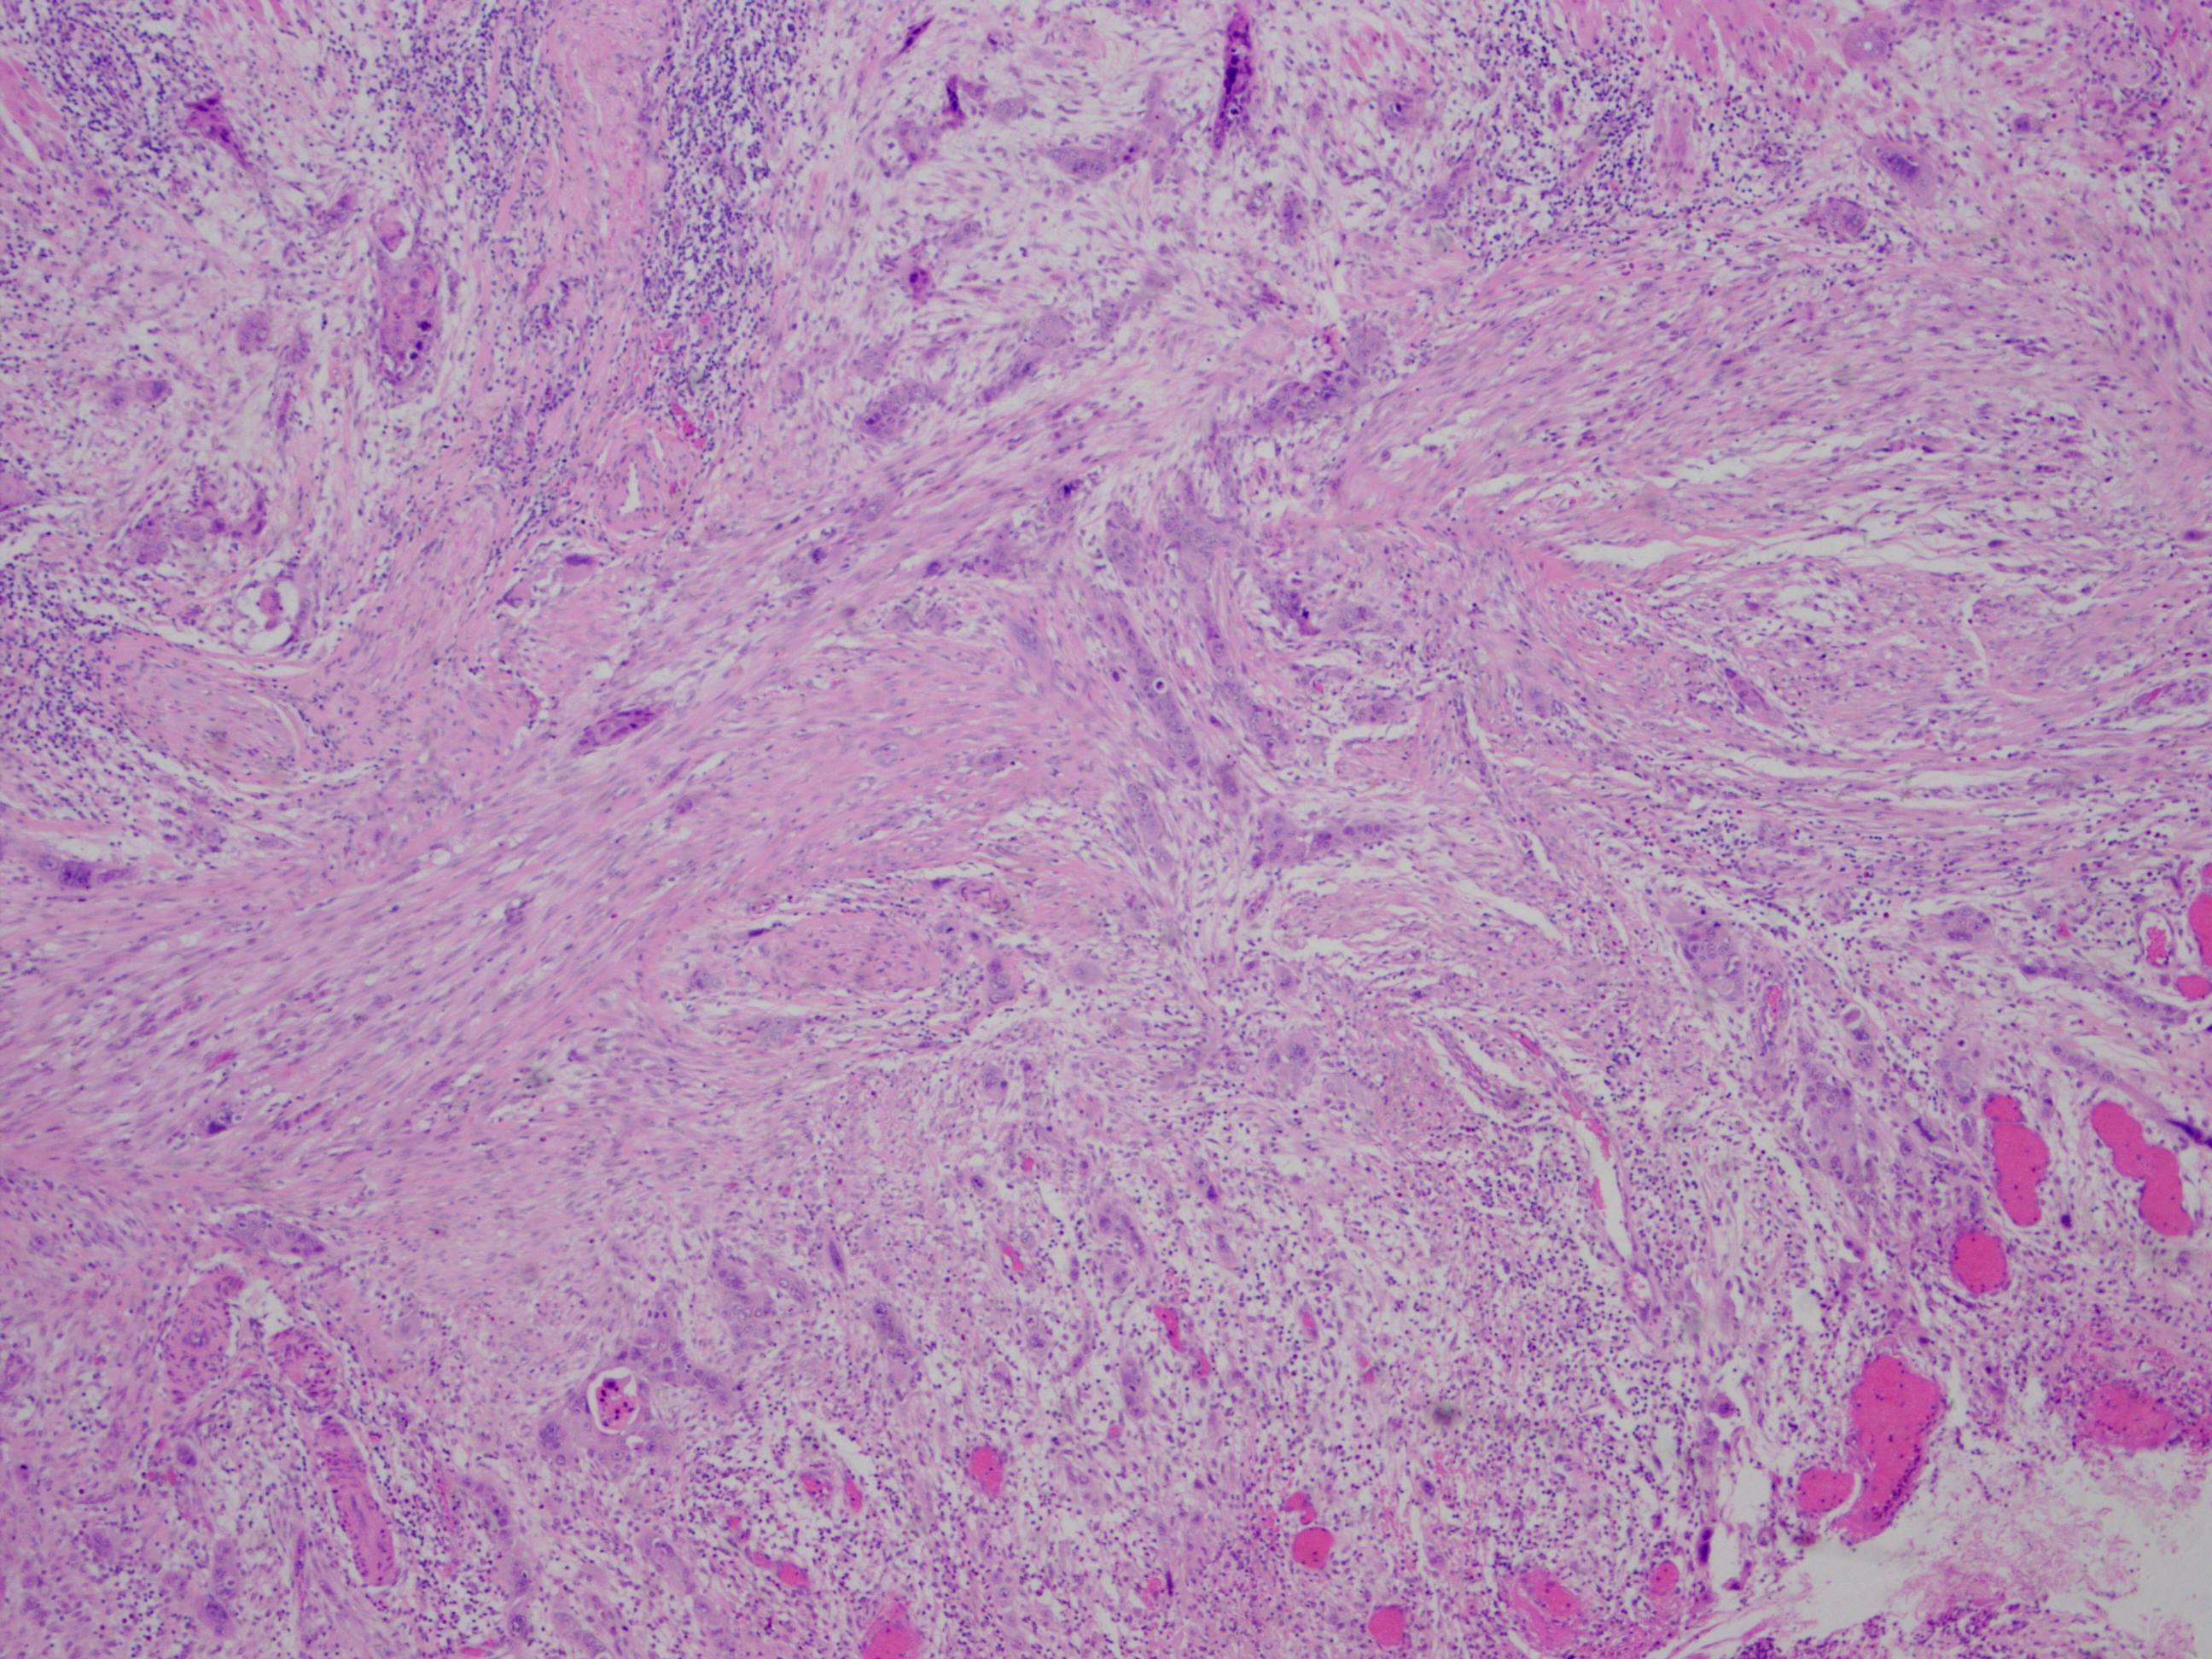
Image 1: H&E stain, 4x objective.
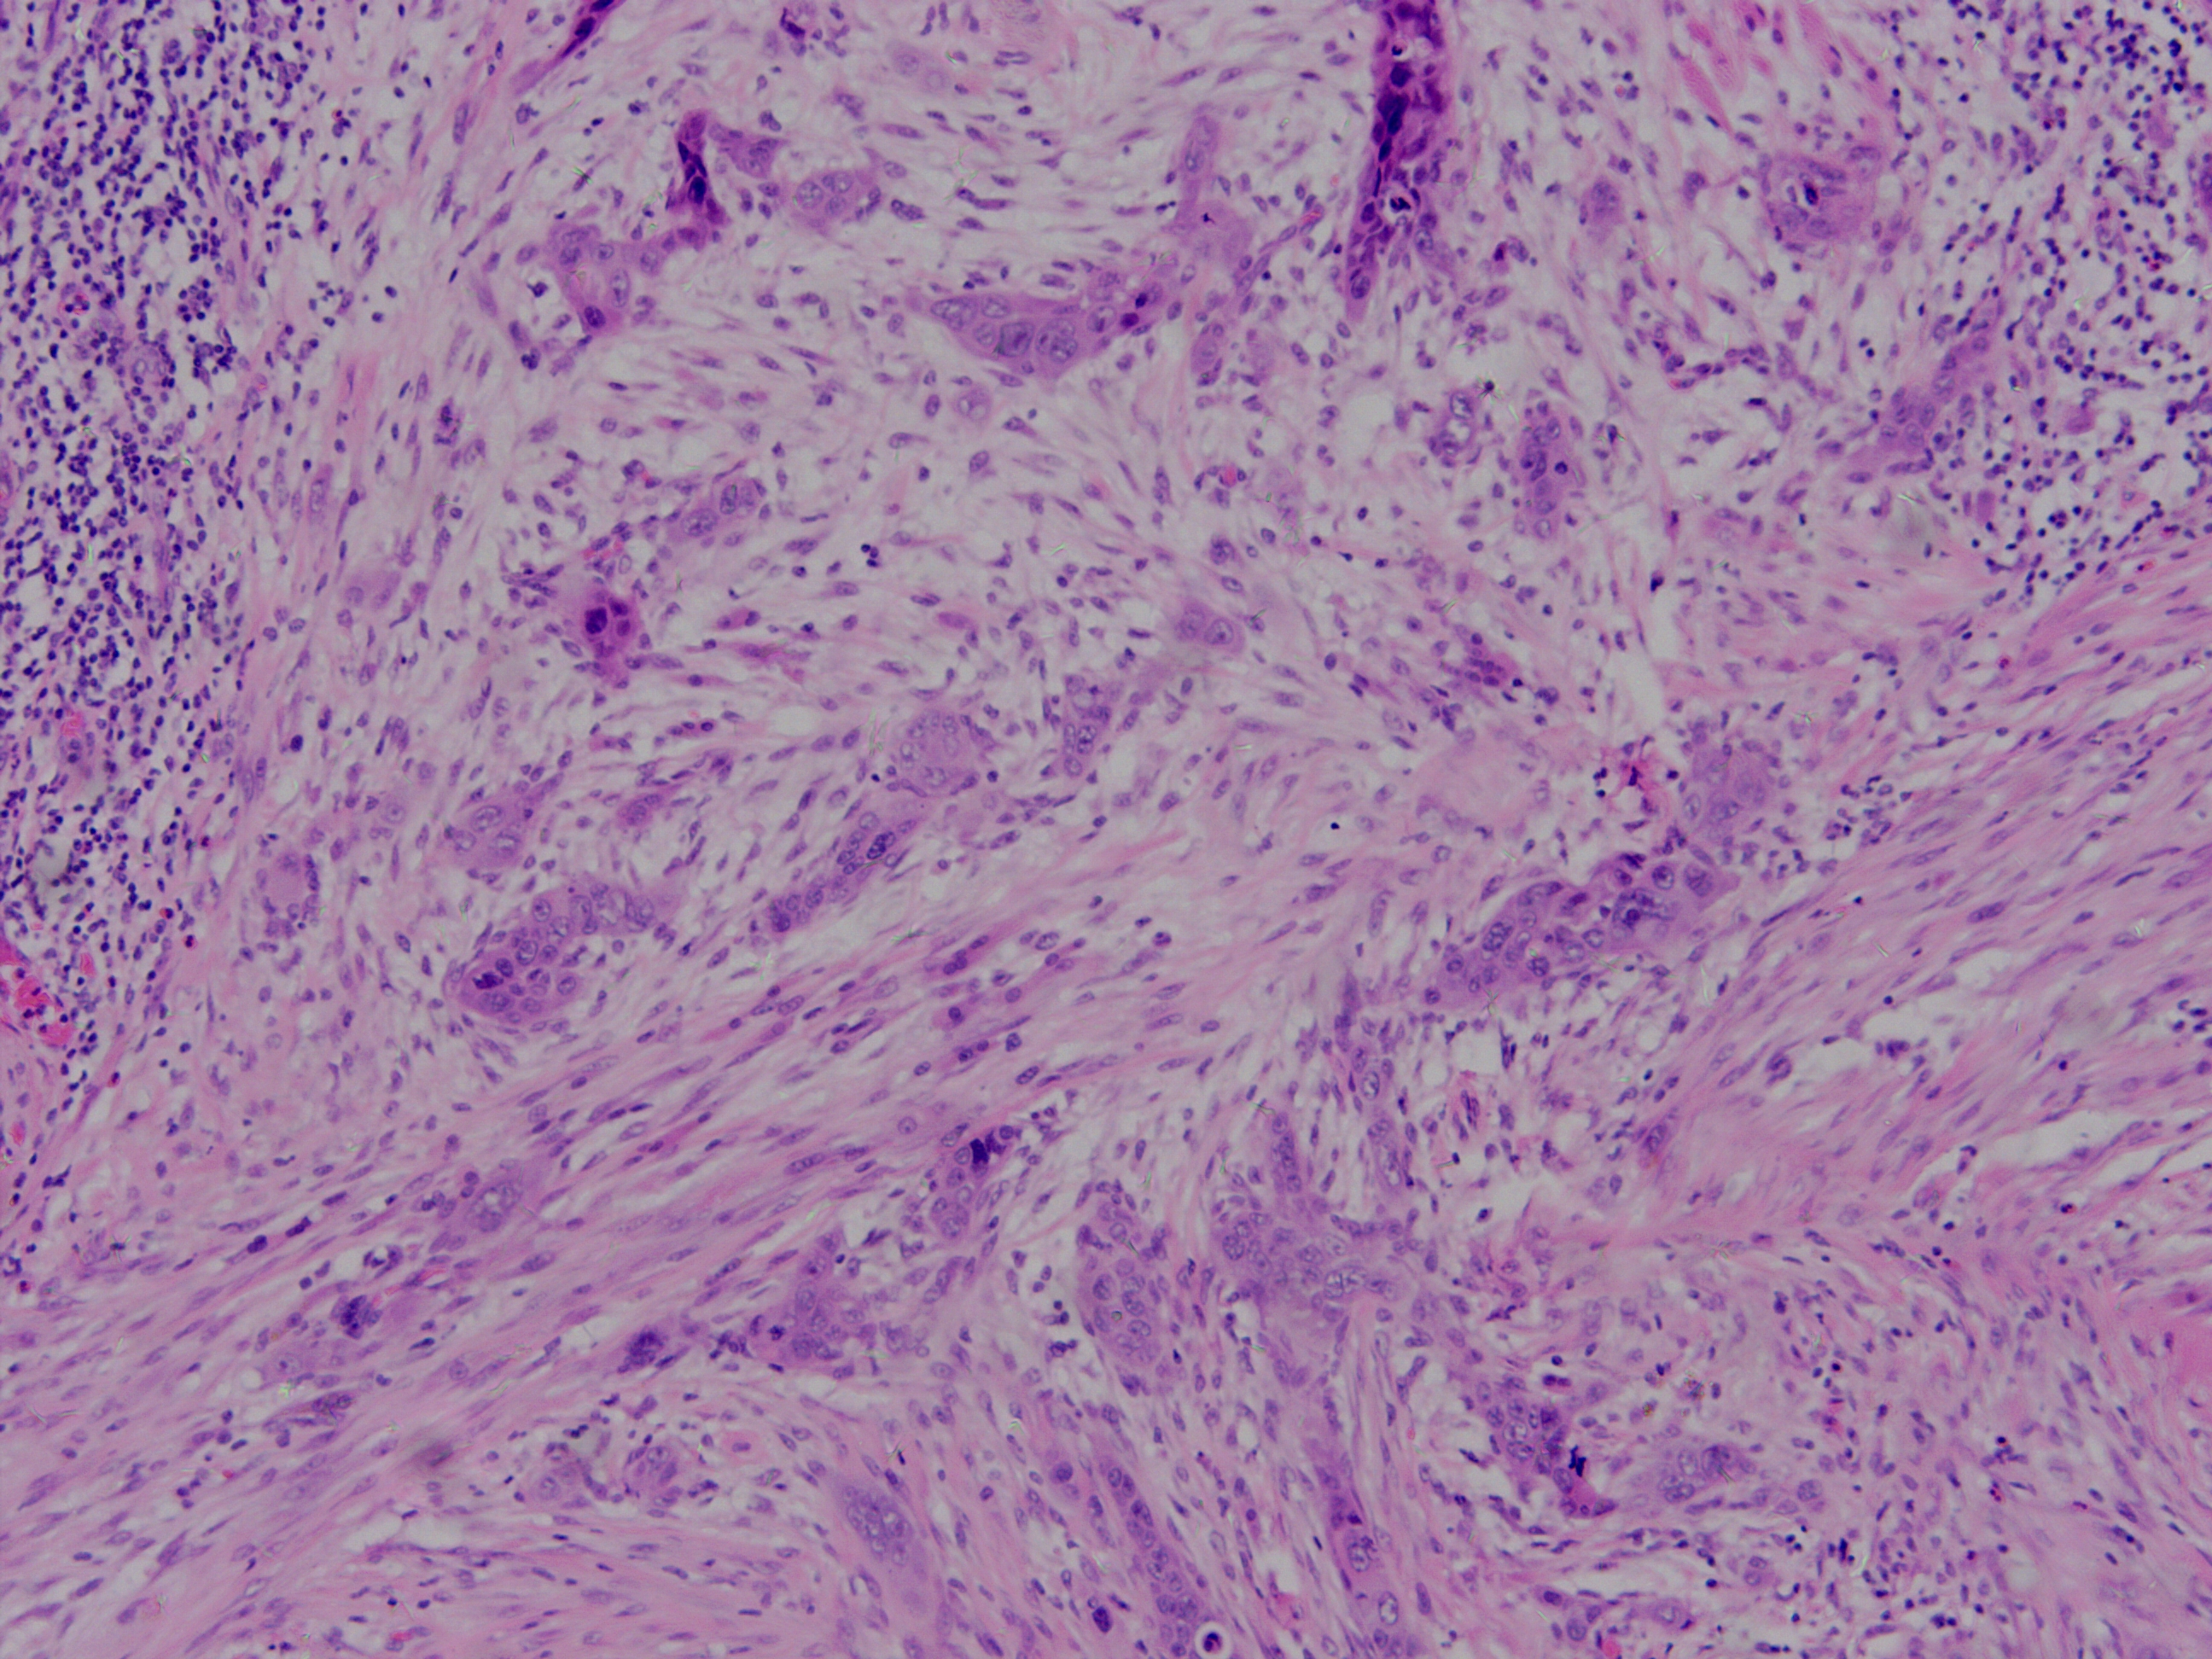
Image 2: H&E stain, 10x objective.
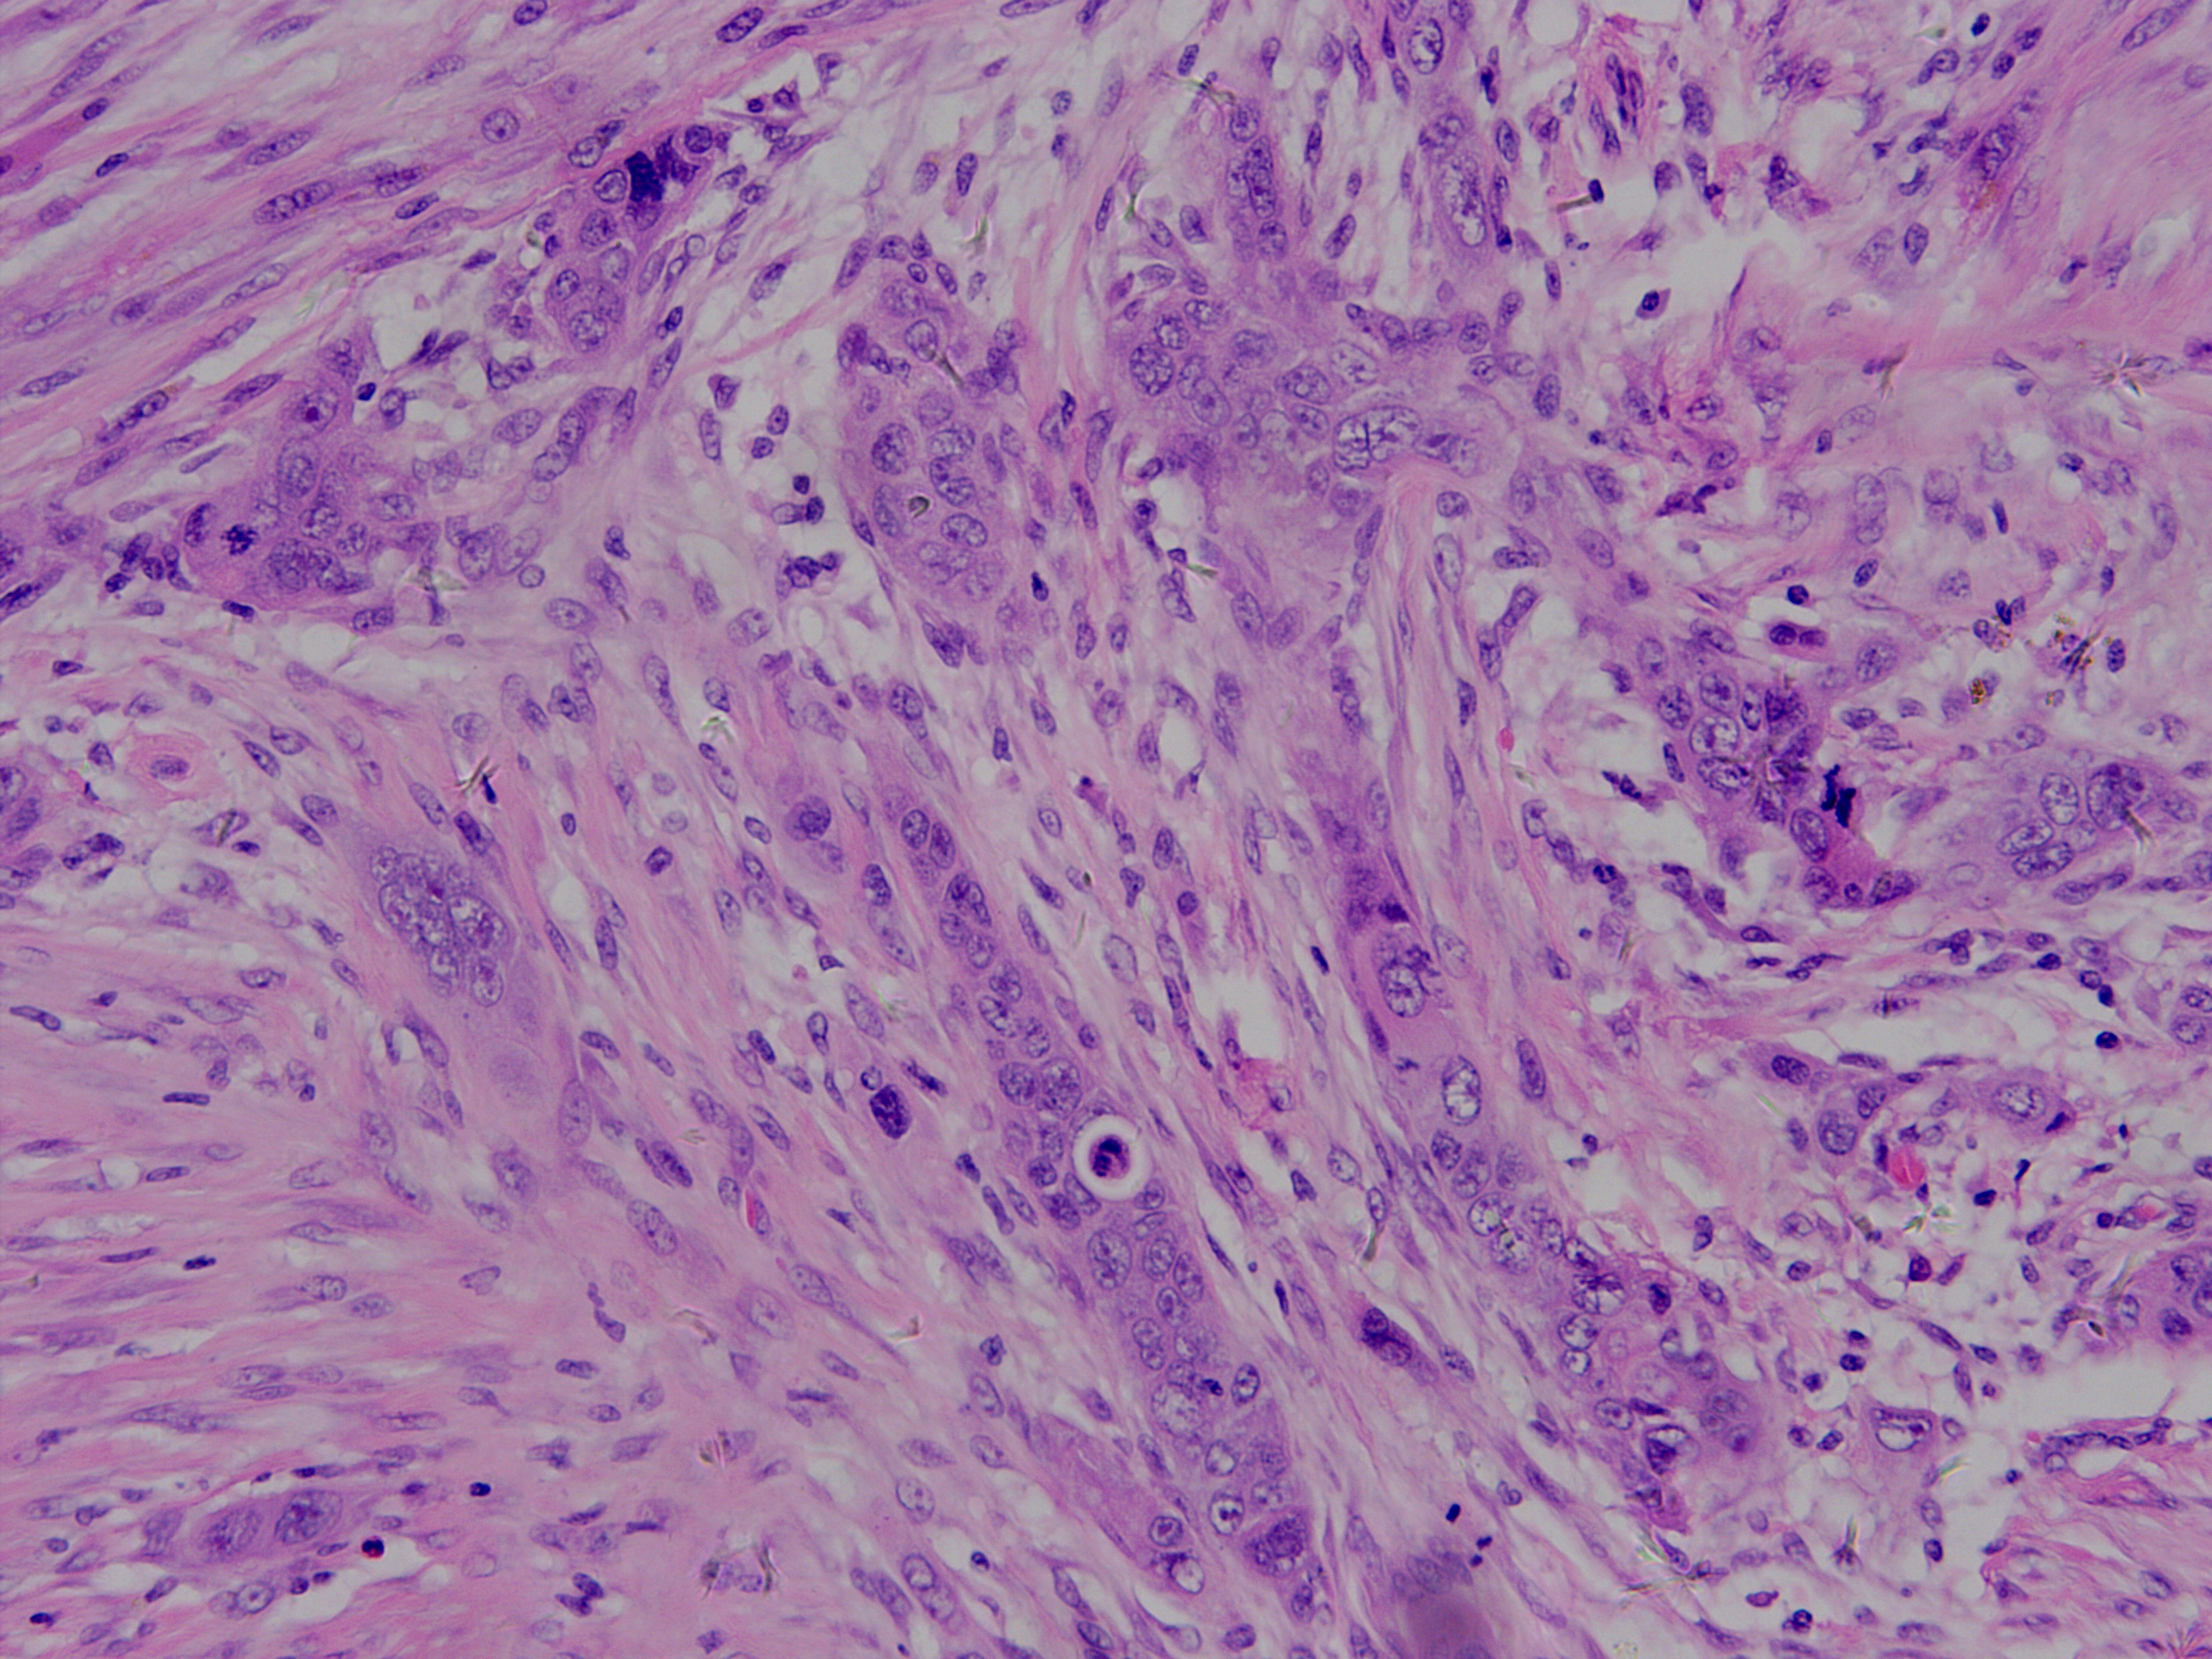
Image 3: H&E stain, 20x objective.
Hematoxylin and eosin section from the oral cavity or oropharynx, with the core of the tumor photographed through the microscope.
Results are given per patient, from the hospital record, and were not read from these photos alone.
The patient's tumor was reported as poorly differentiated squamous cell carcinoma (G3). The record notes vascular invasion and perineural invasion. The record does not list regional lymph node metastasis. The resection margin was recorded as clear of tumor.